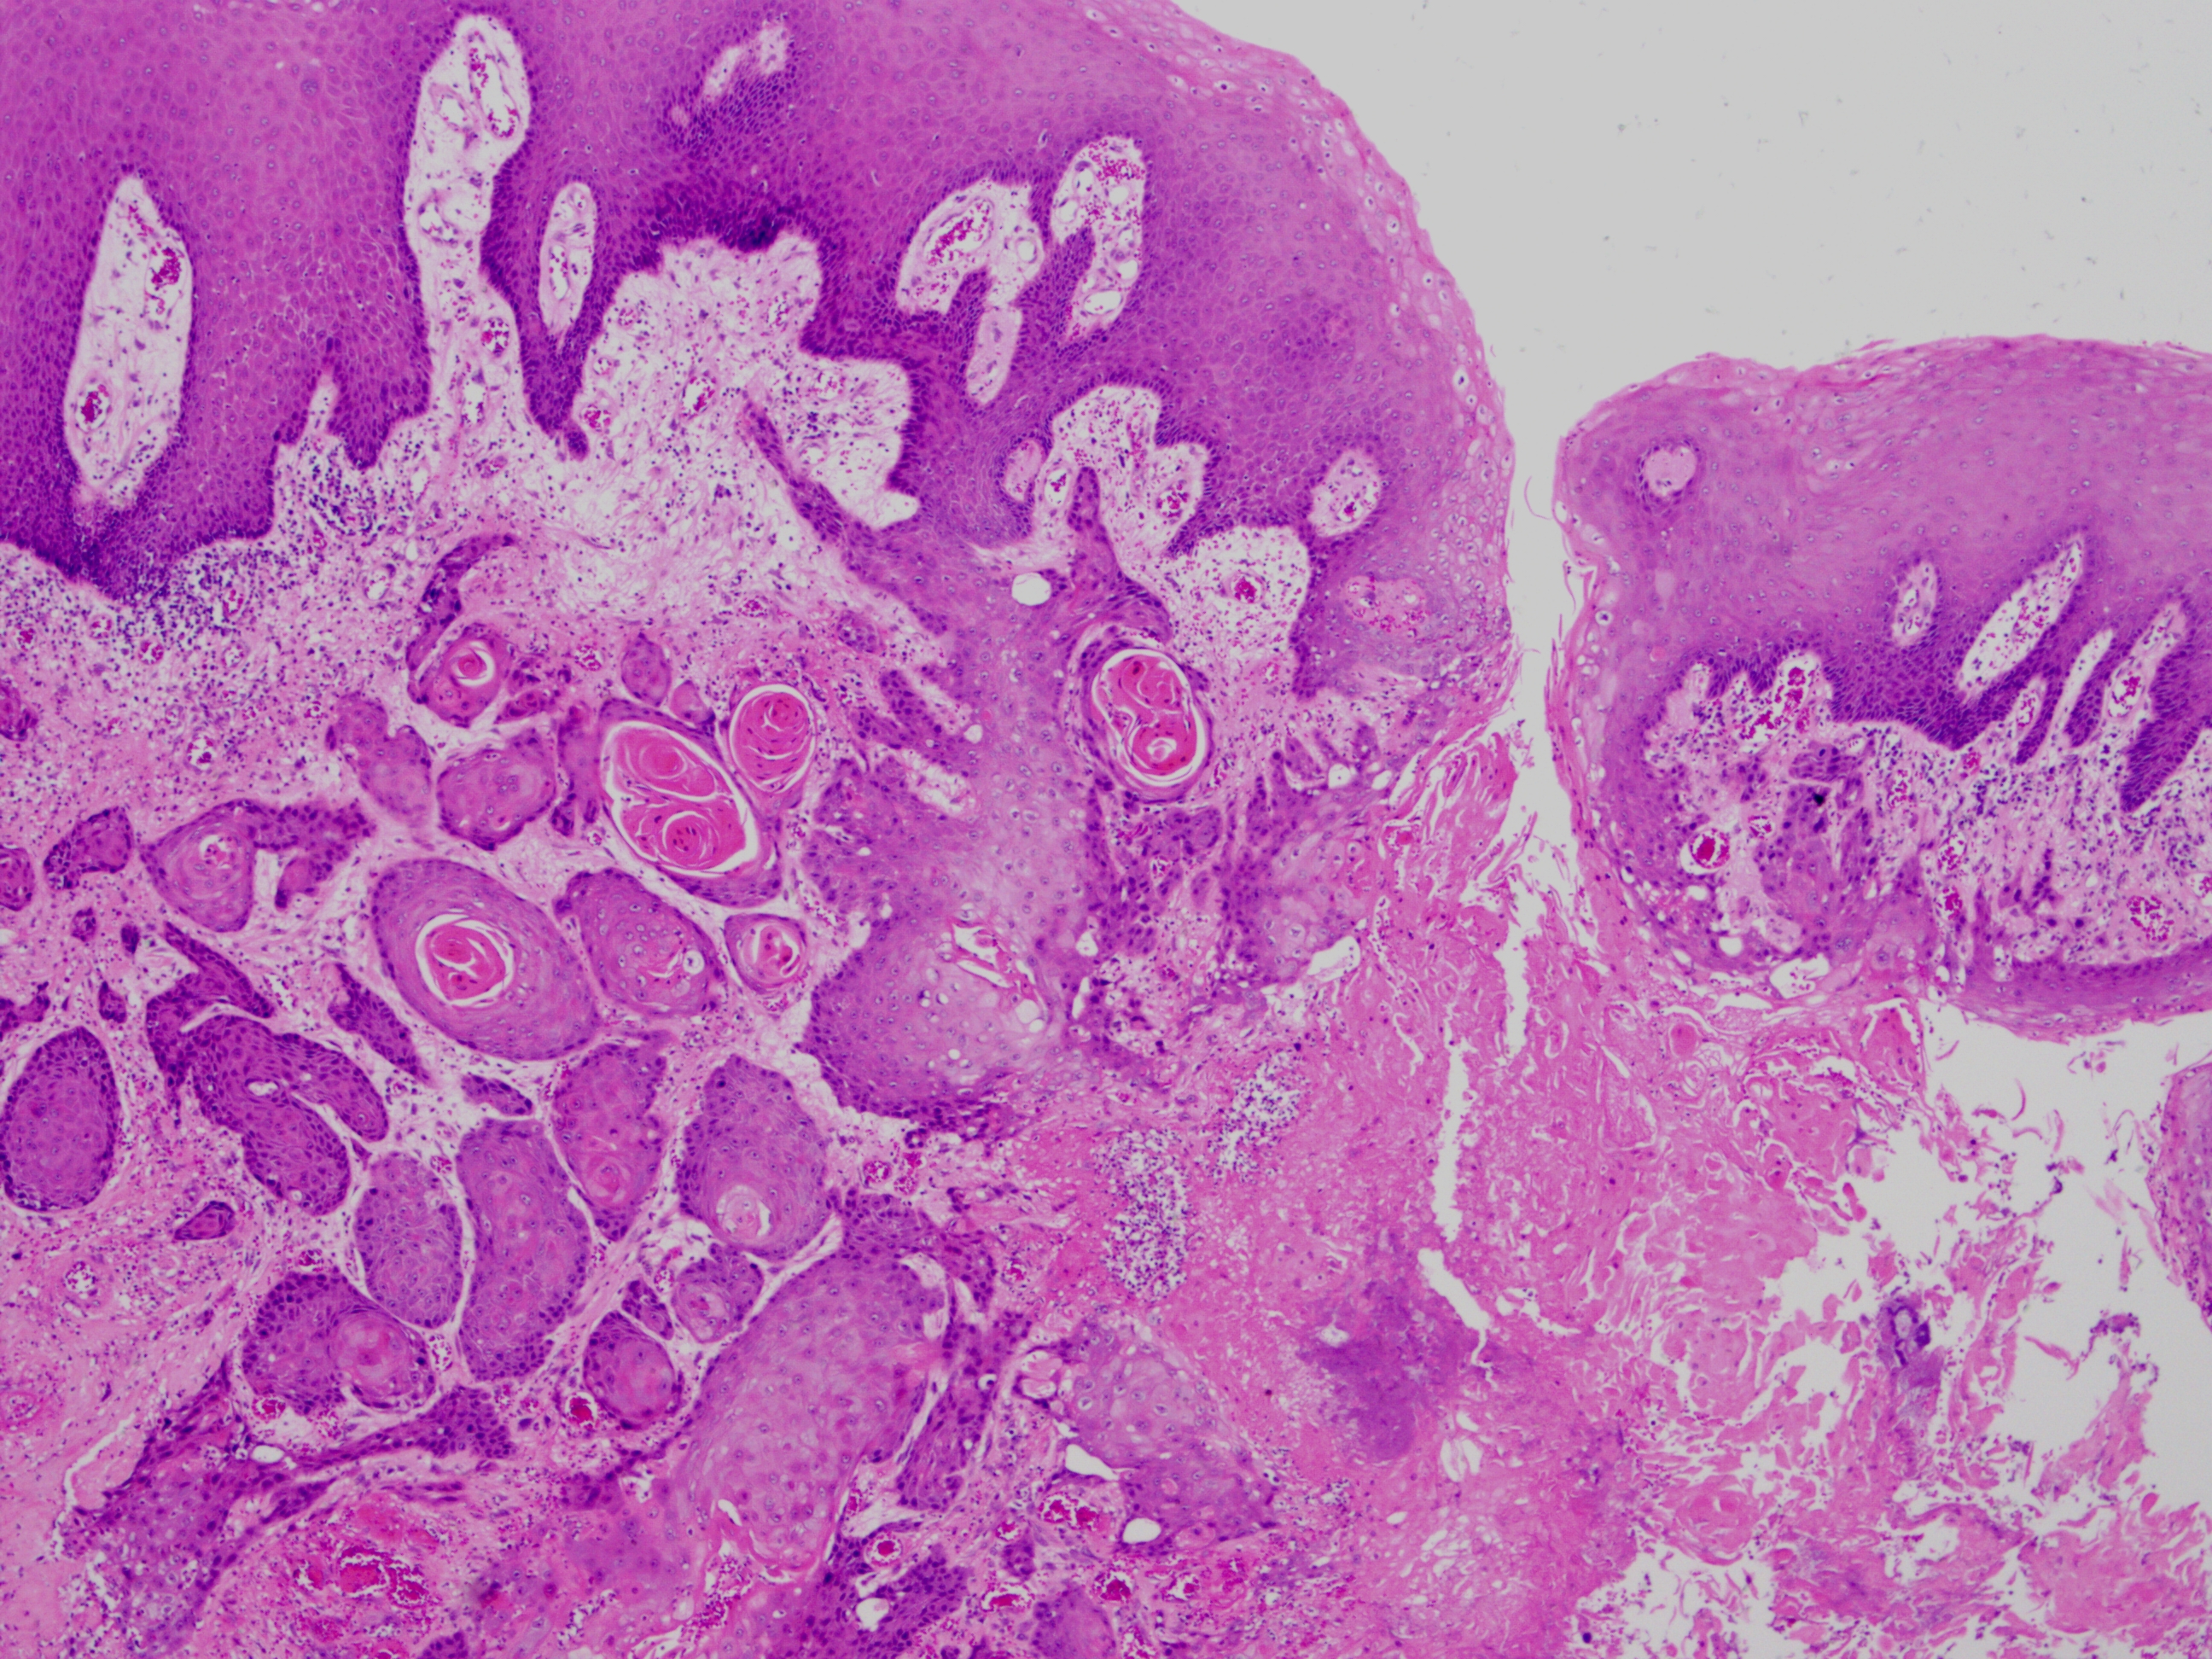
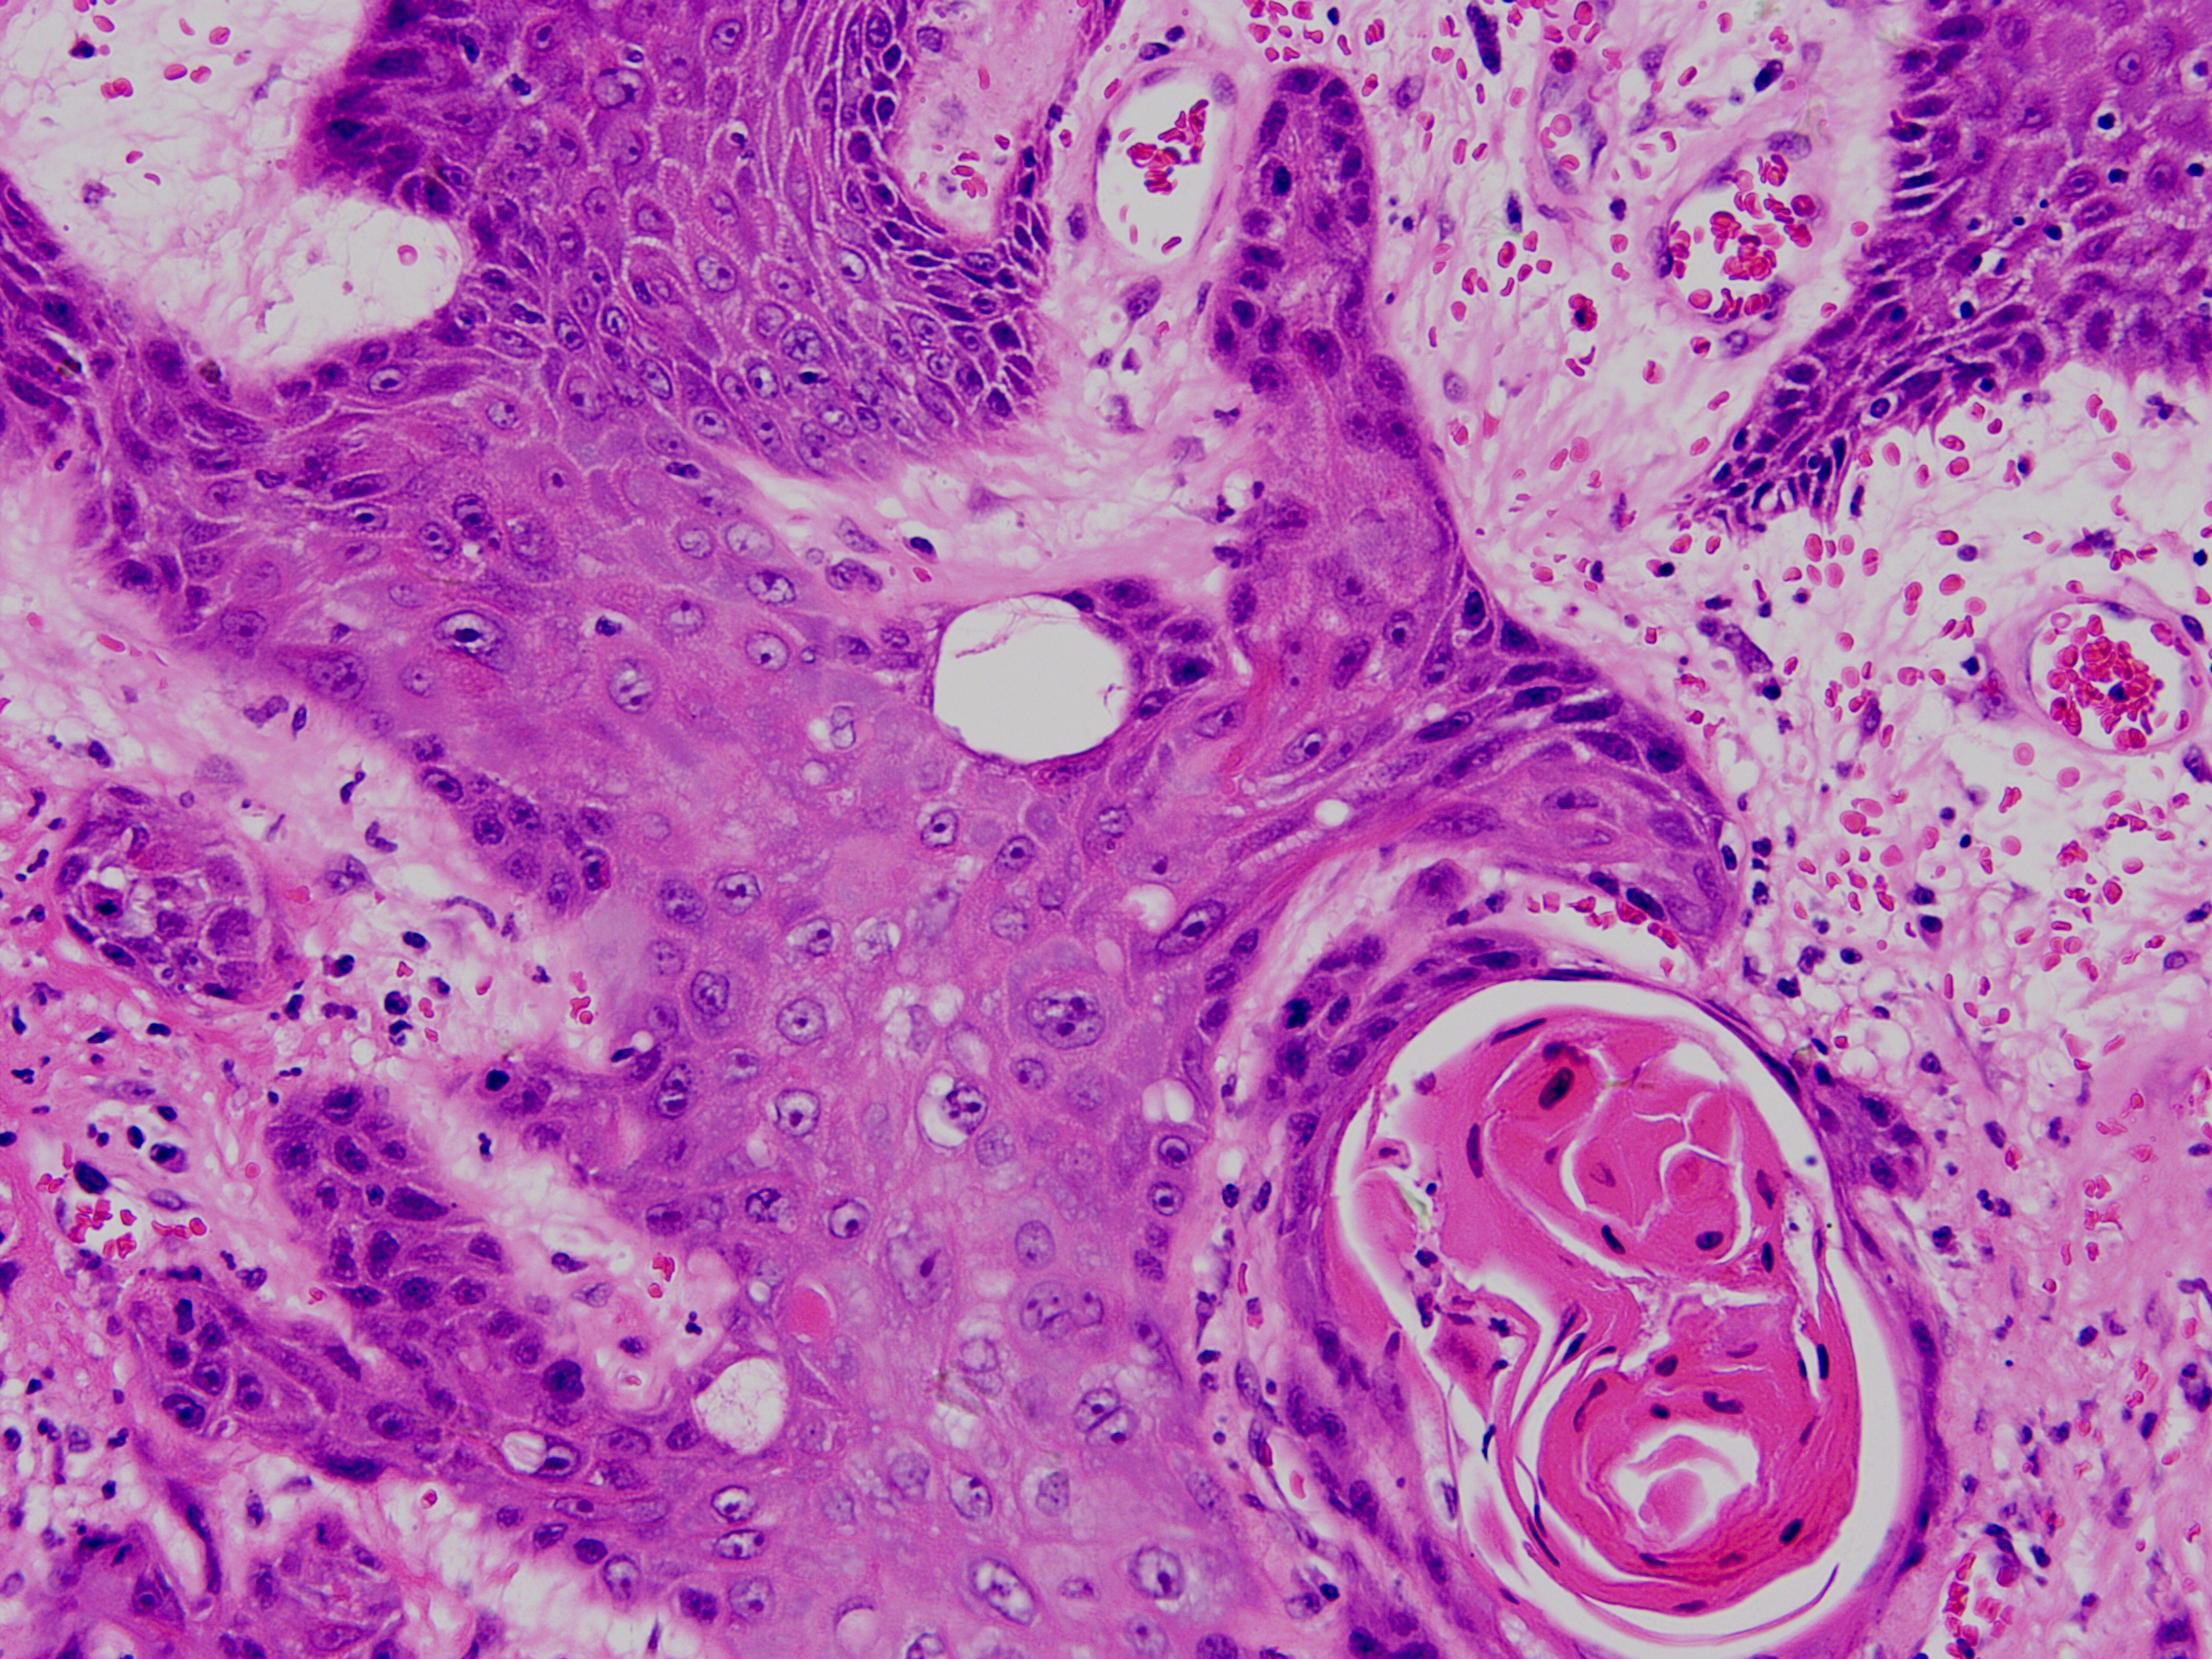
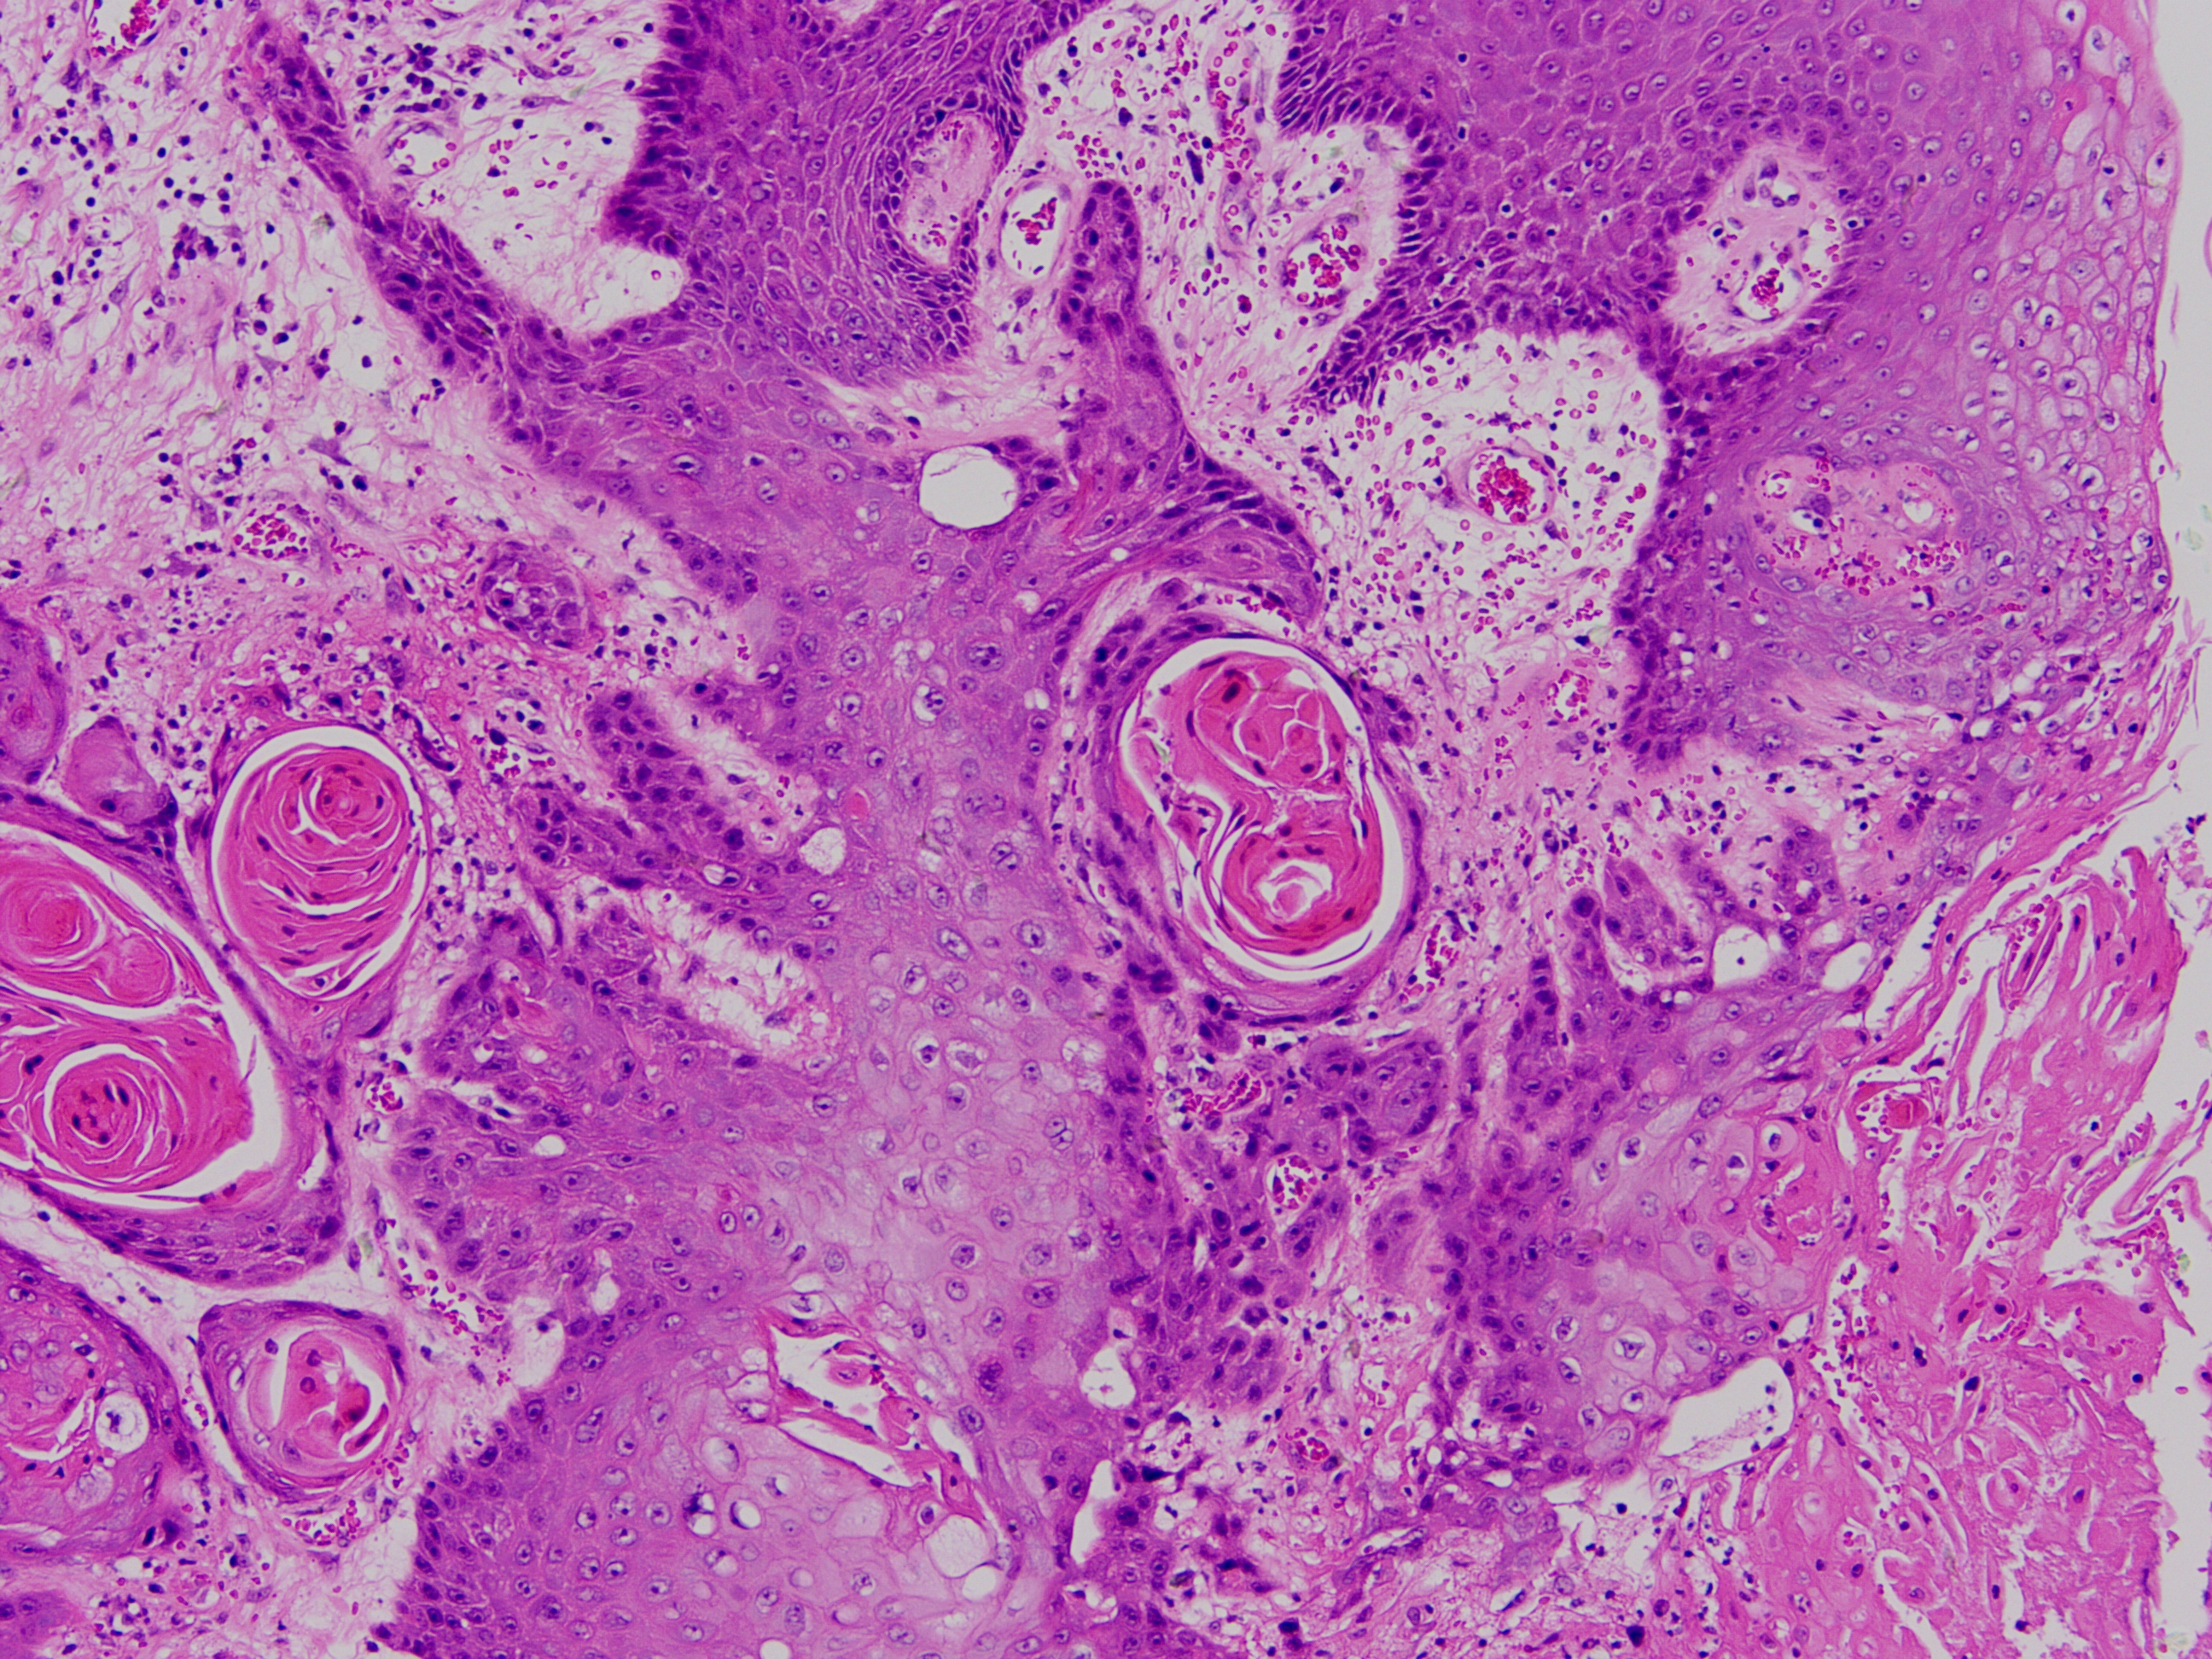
Formalin-fixed, paraffin-embedded tissue from the tongue, stained with H&E; three microscope photos from the lesion at ×40, ×200 and ×100, in that order.
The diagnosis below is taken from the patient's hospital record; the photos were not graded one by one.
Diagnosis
Moderately differentiated oral squamous cell carcinoma.